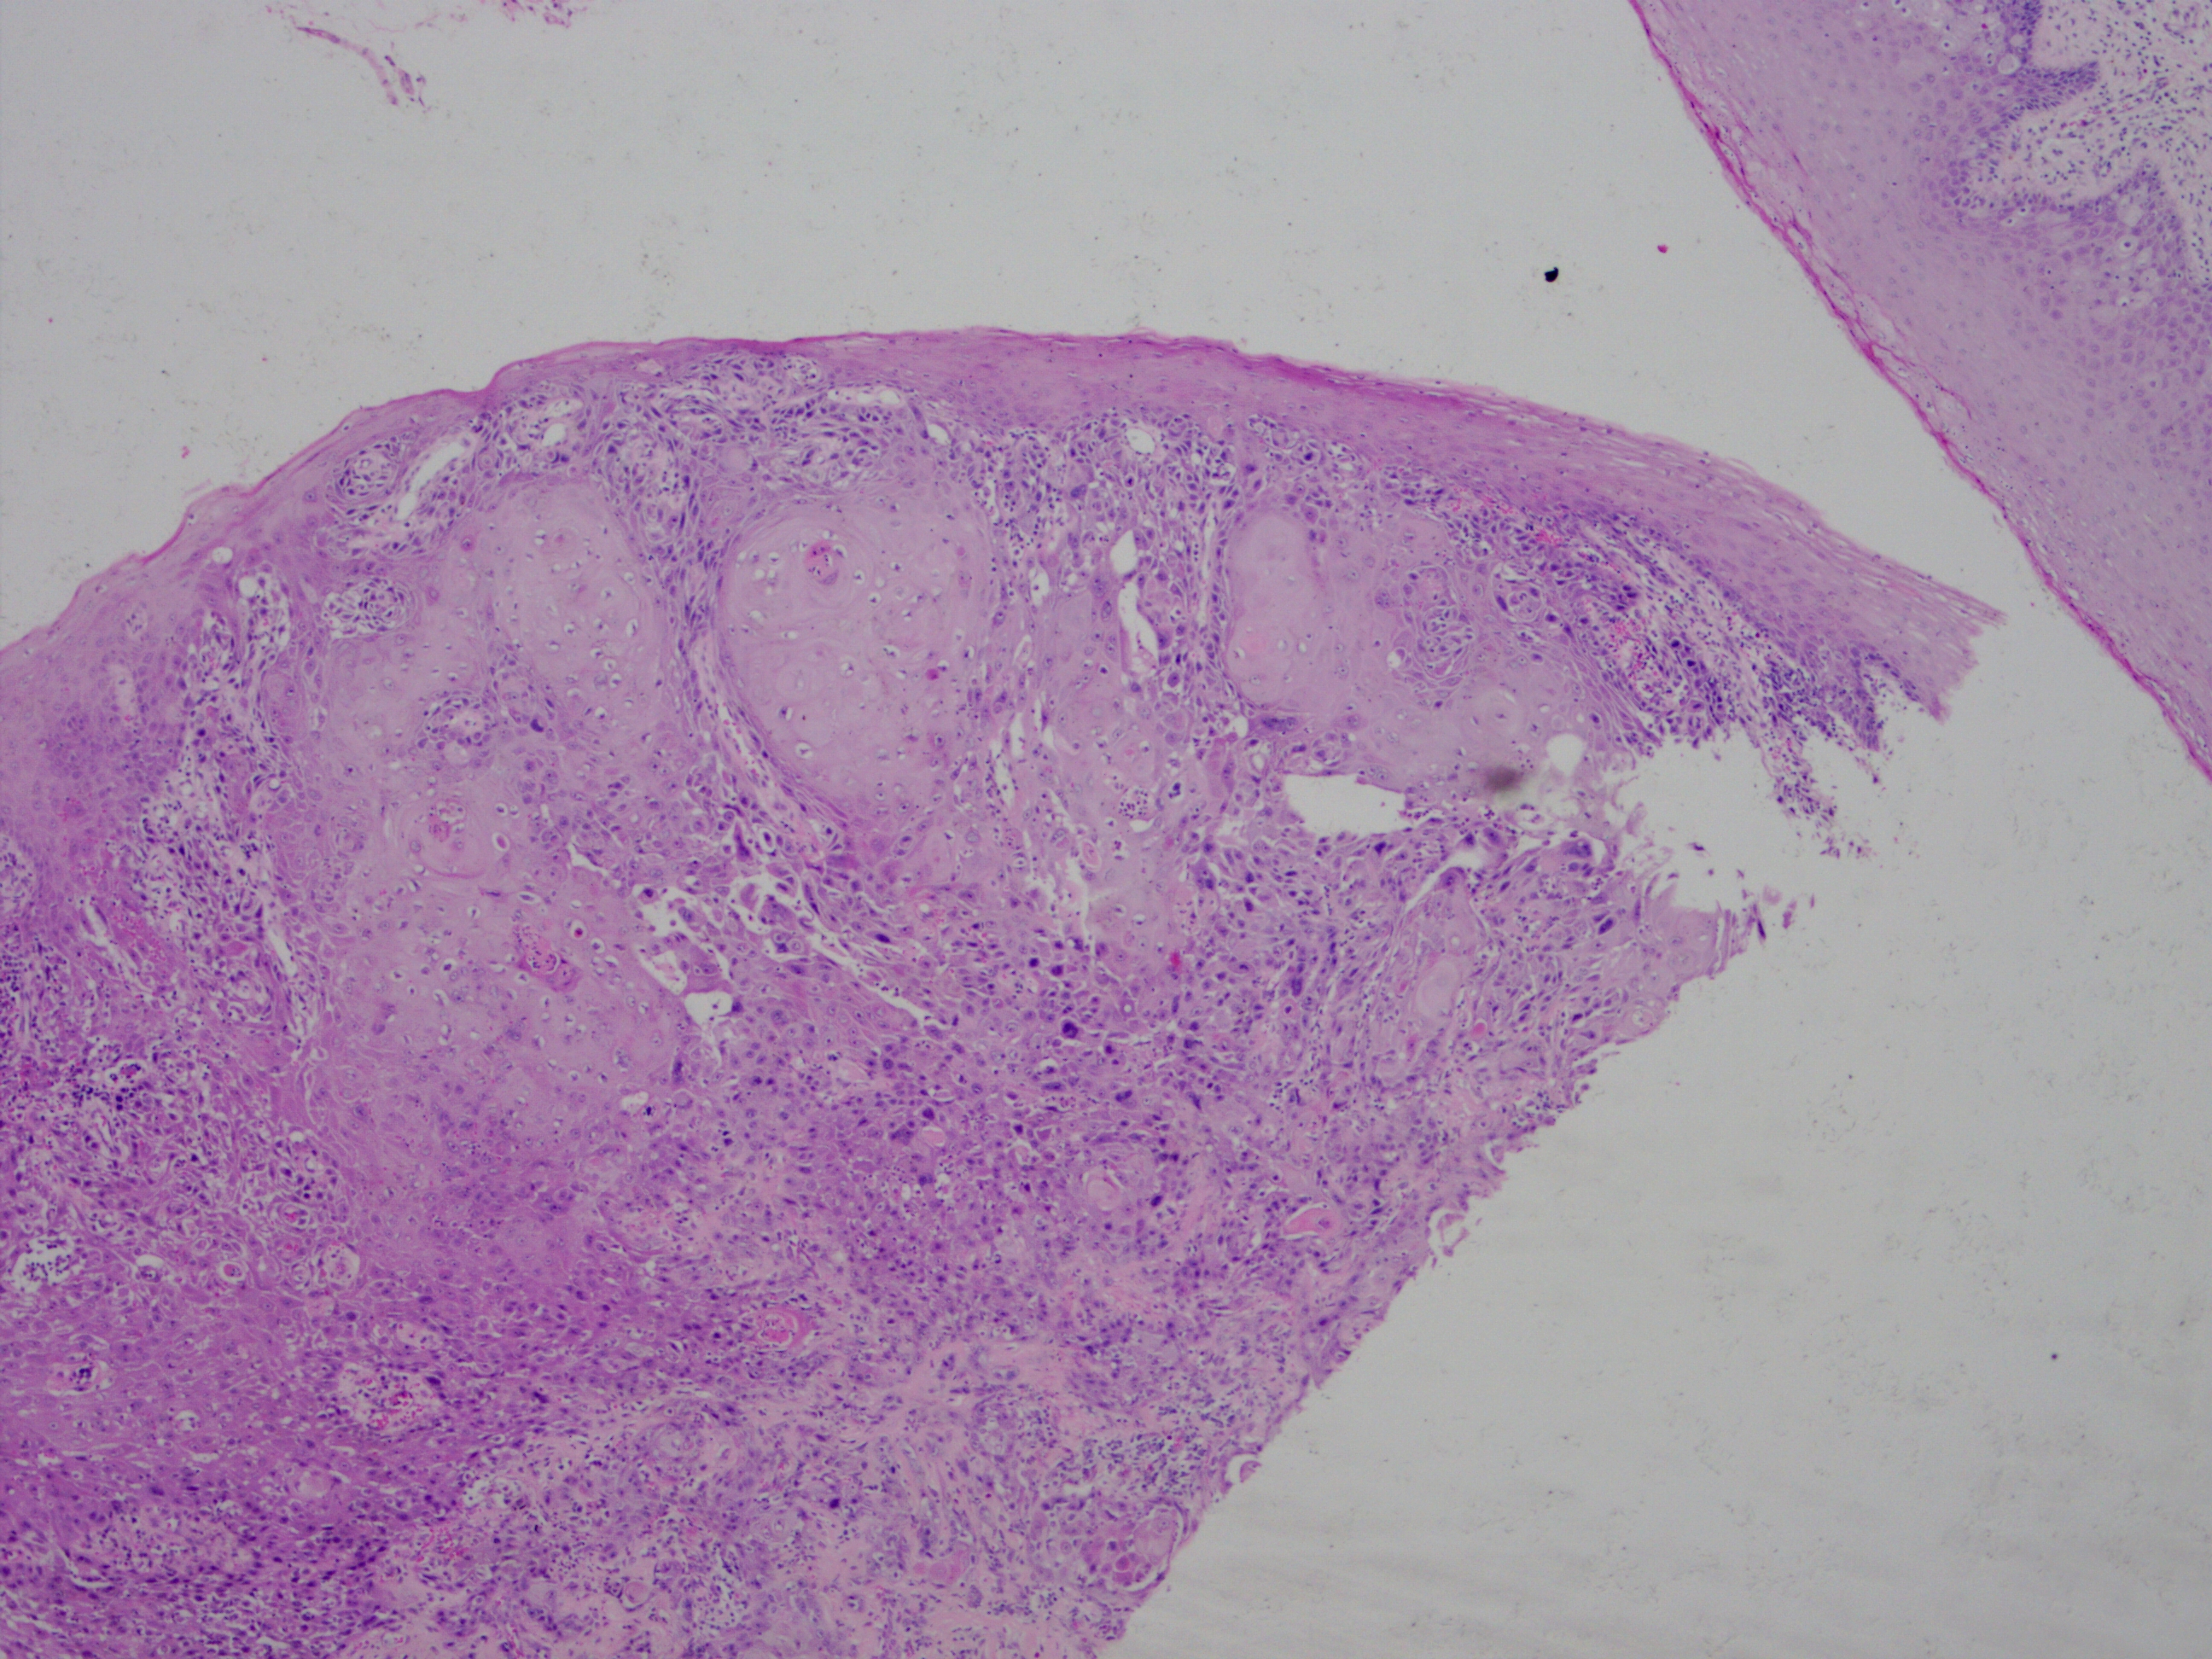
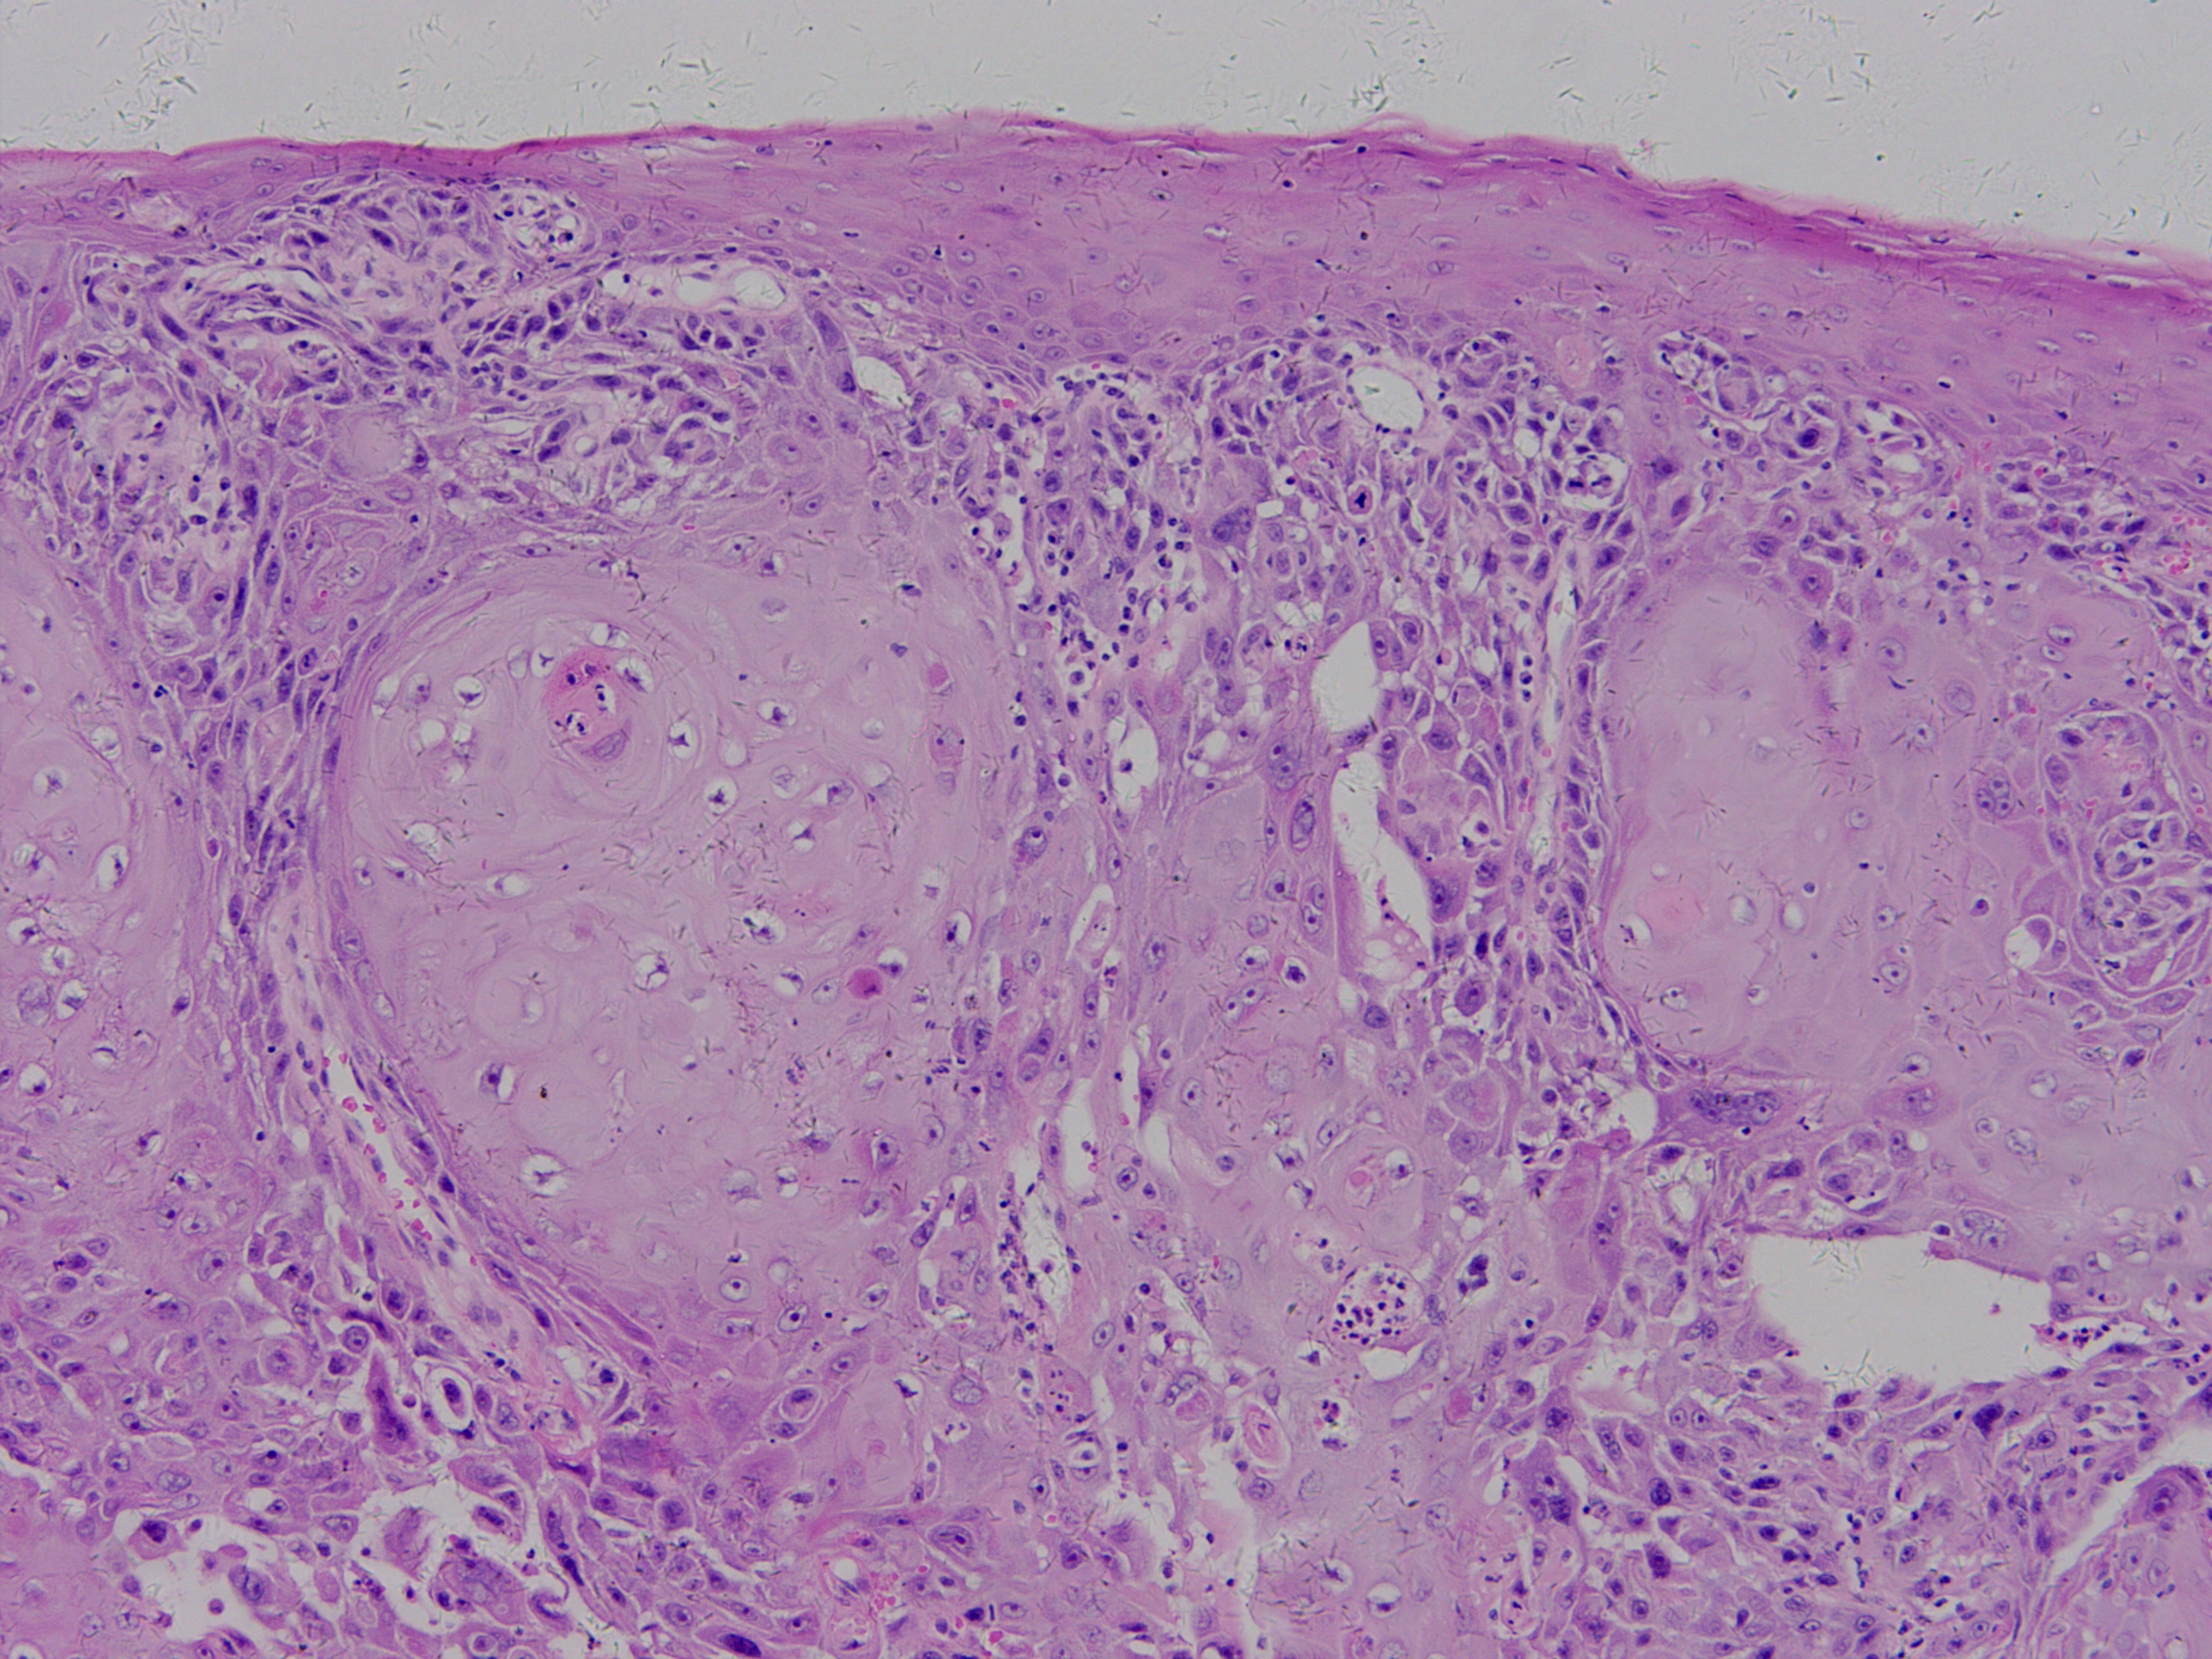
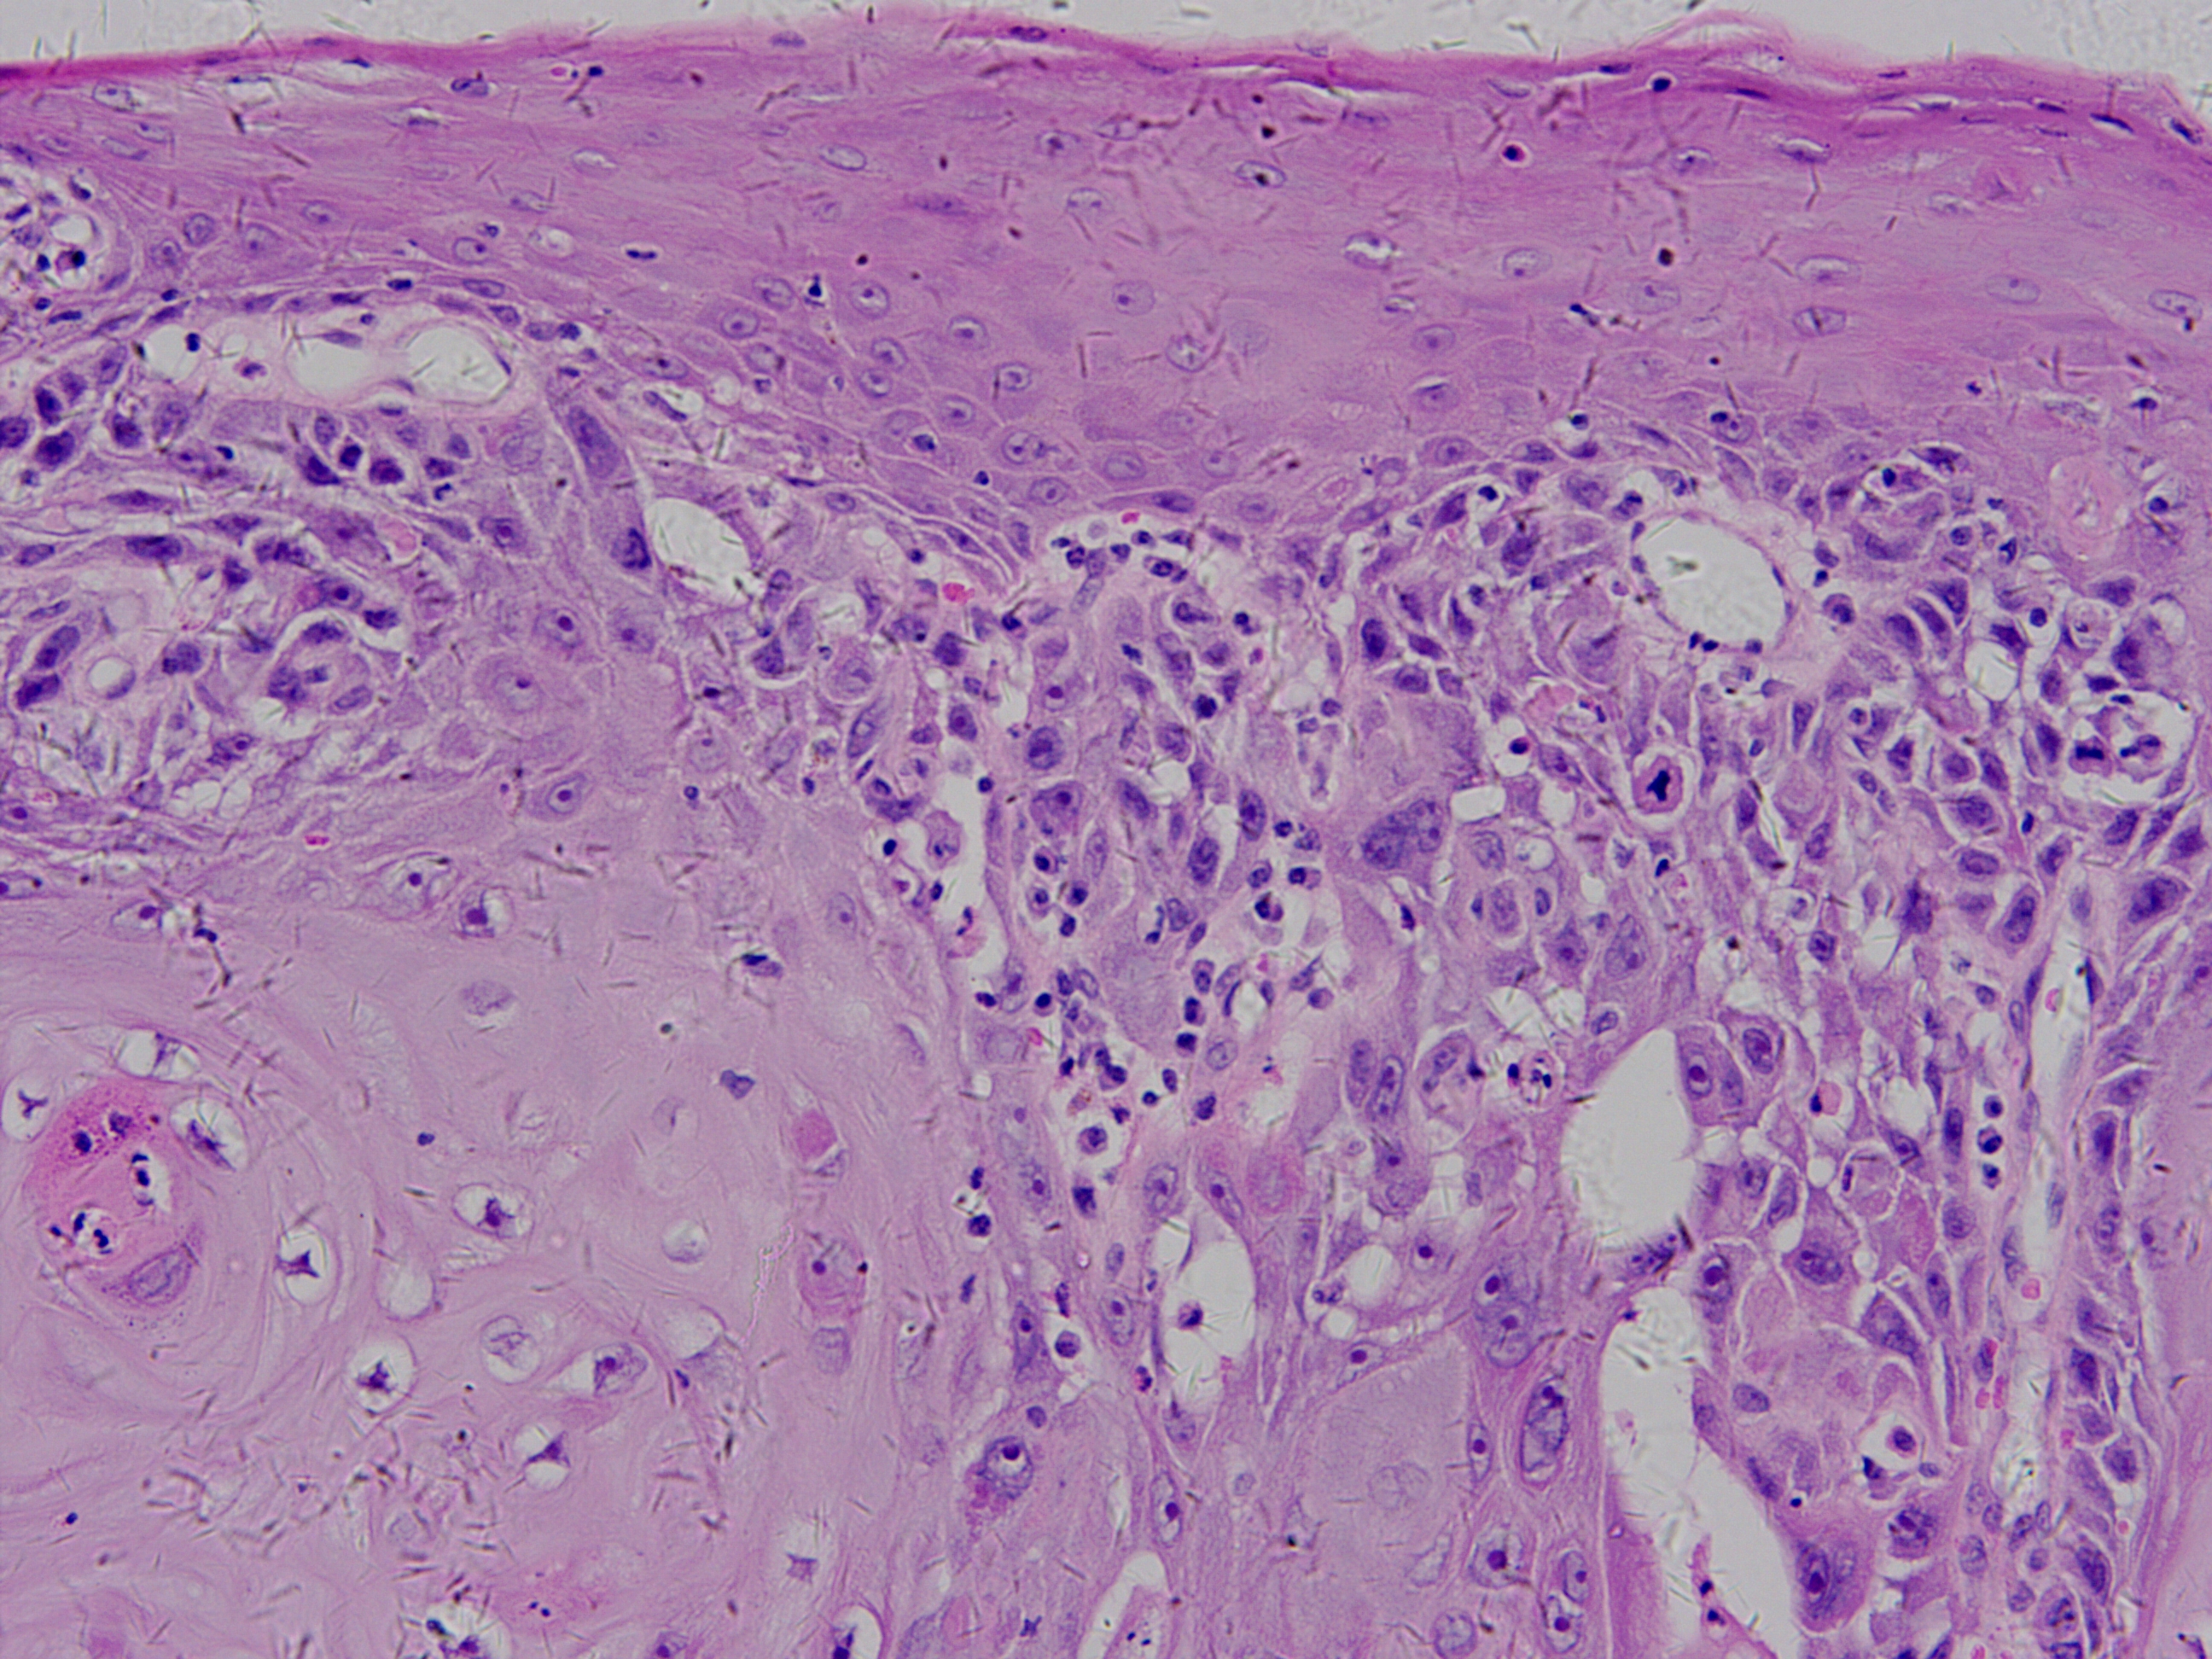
Paraffin section from the gingiva or jaw, H&E: three views of one area from the lesion at original magnifications of x40, x100 and x200, in that order.
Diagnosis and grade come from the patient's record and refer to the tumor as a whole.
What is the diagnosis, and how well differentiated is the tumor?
Moderately differentiated squamous cell carcinoma (G2).